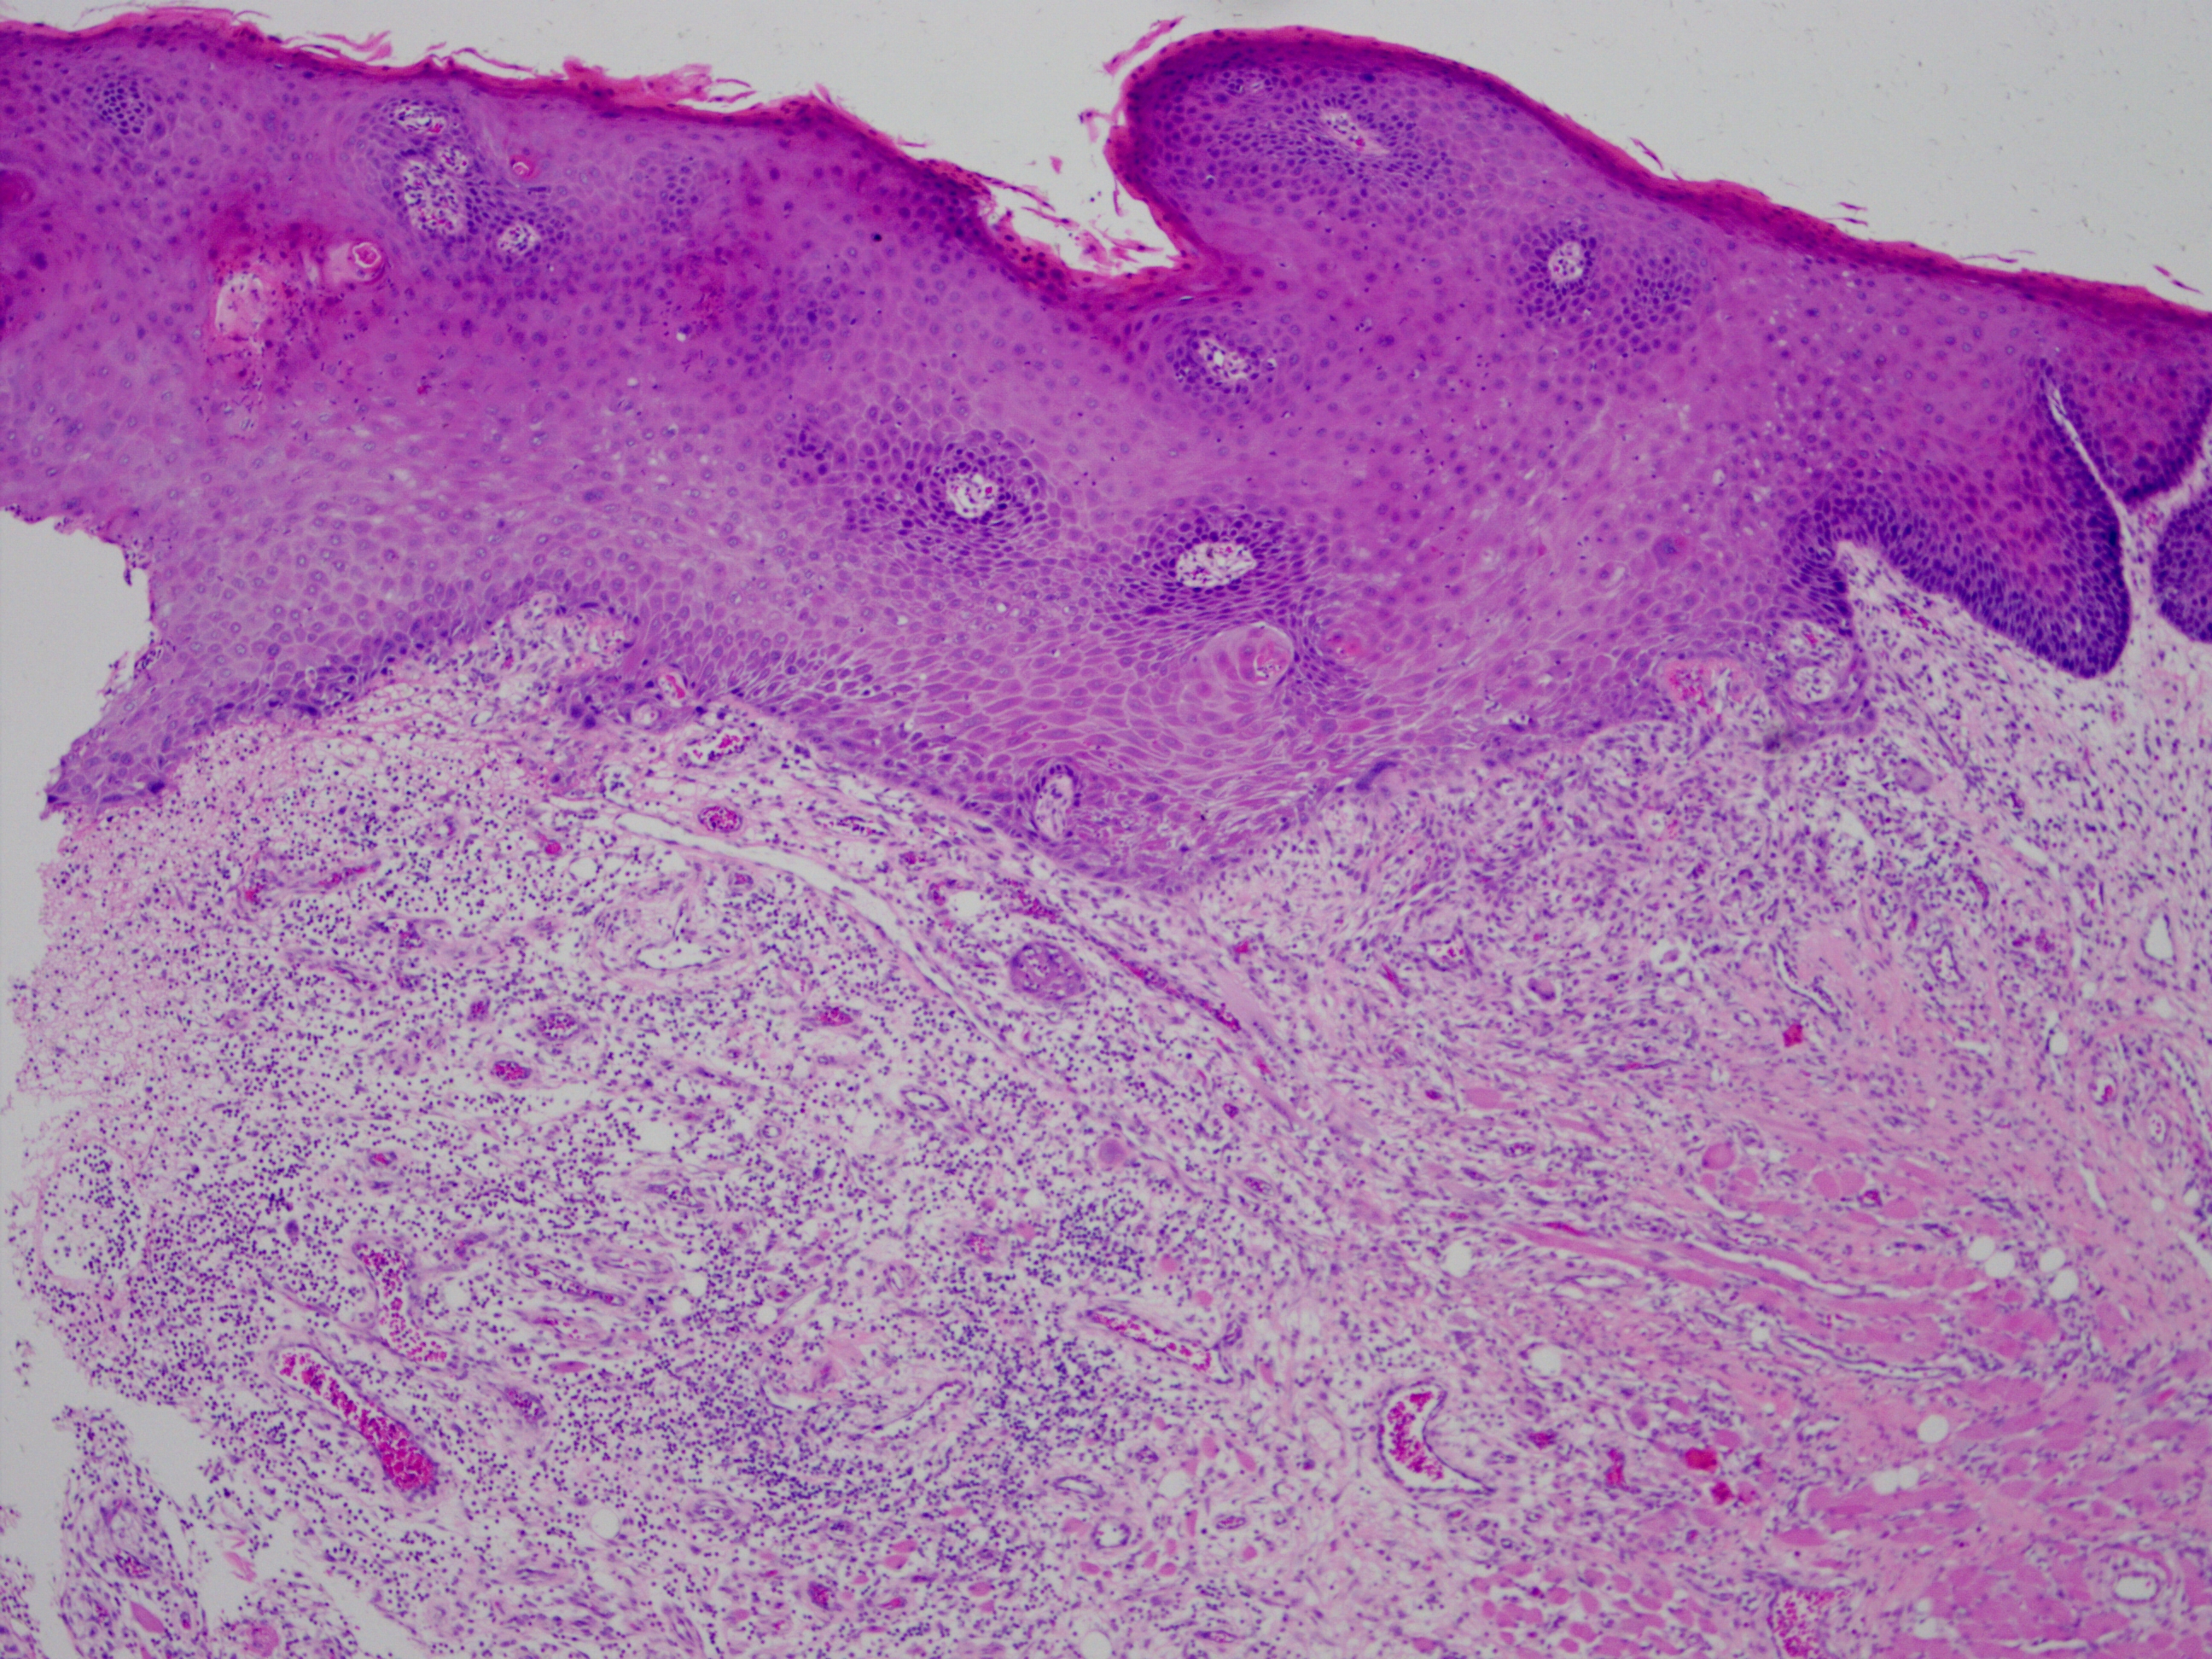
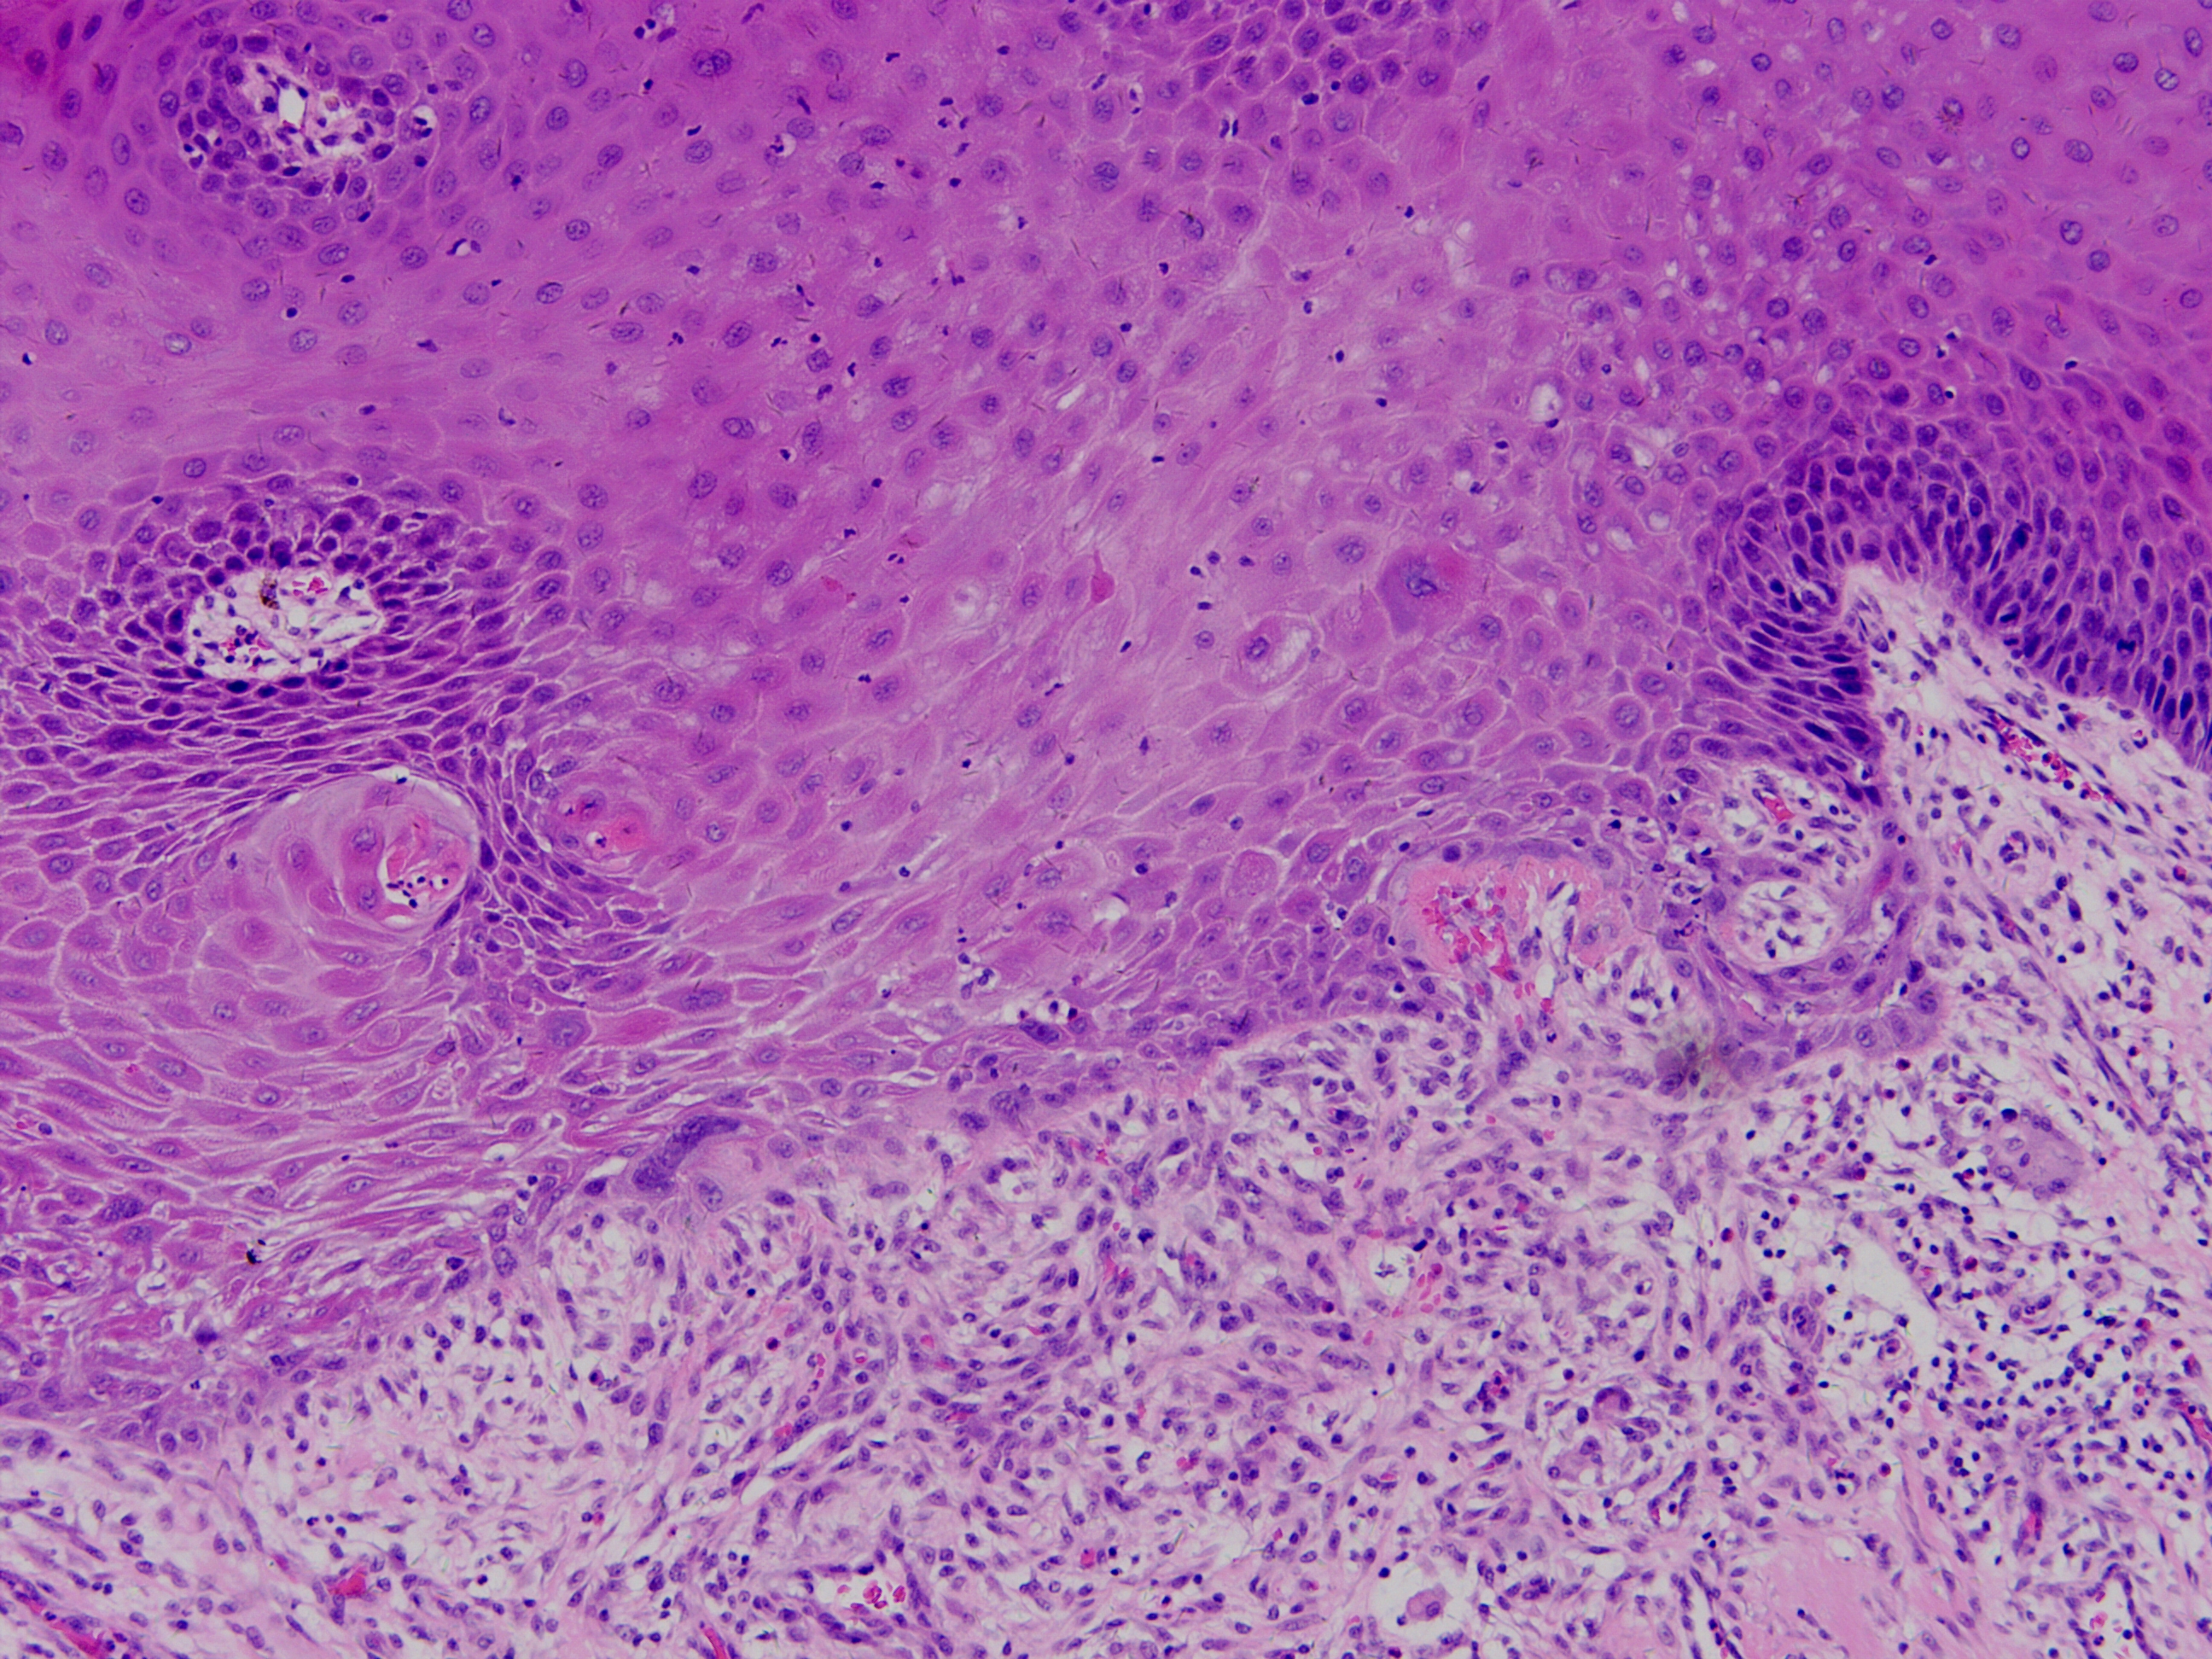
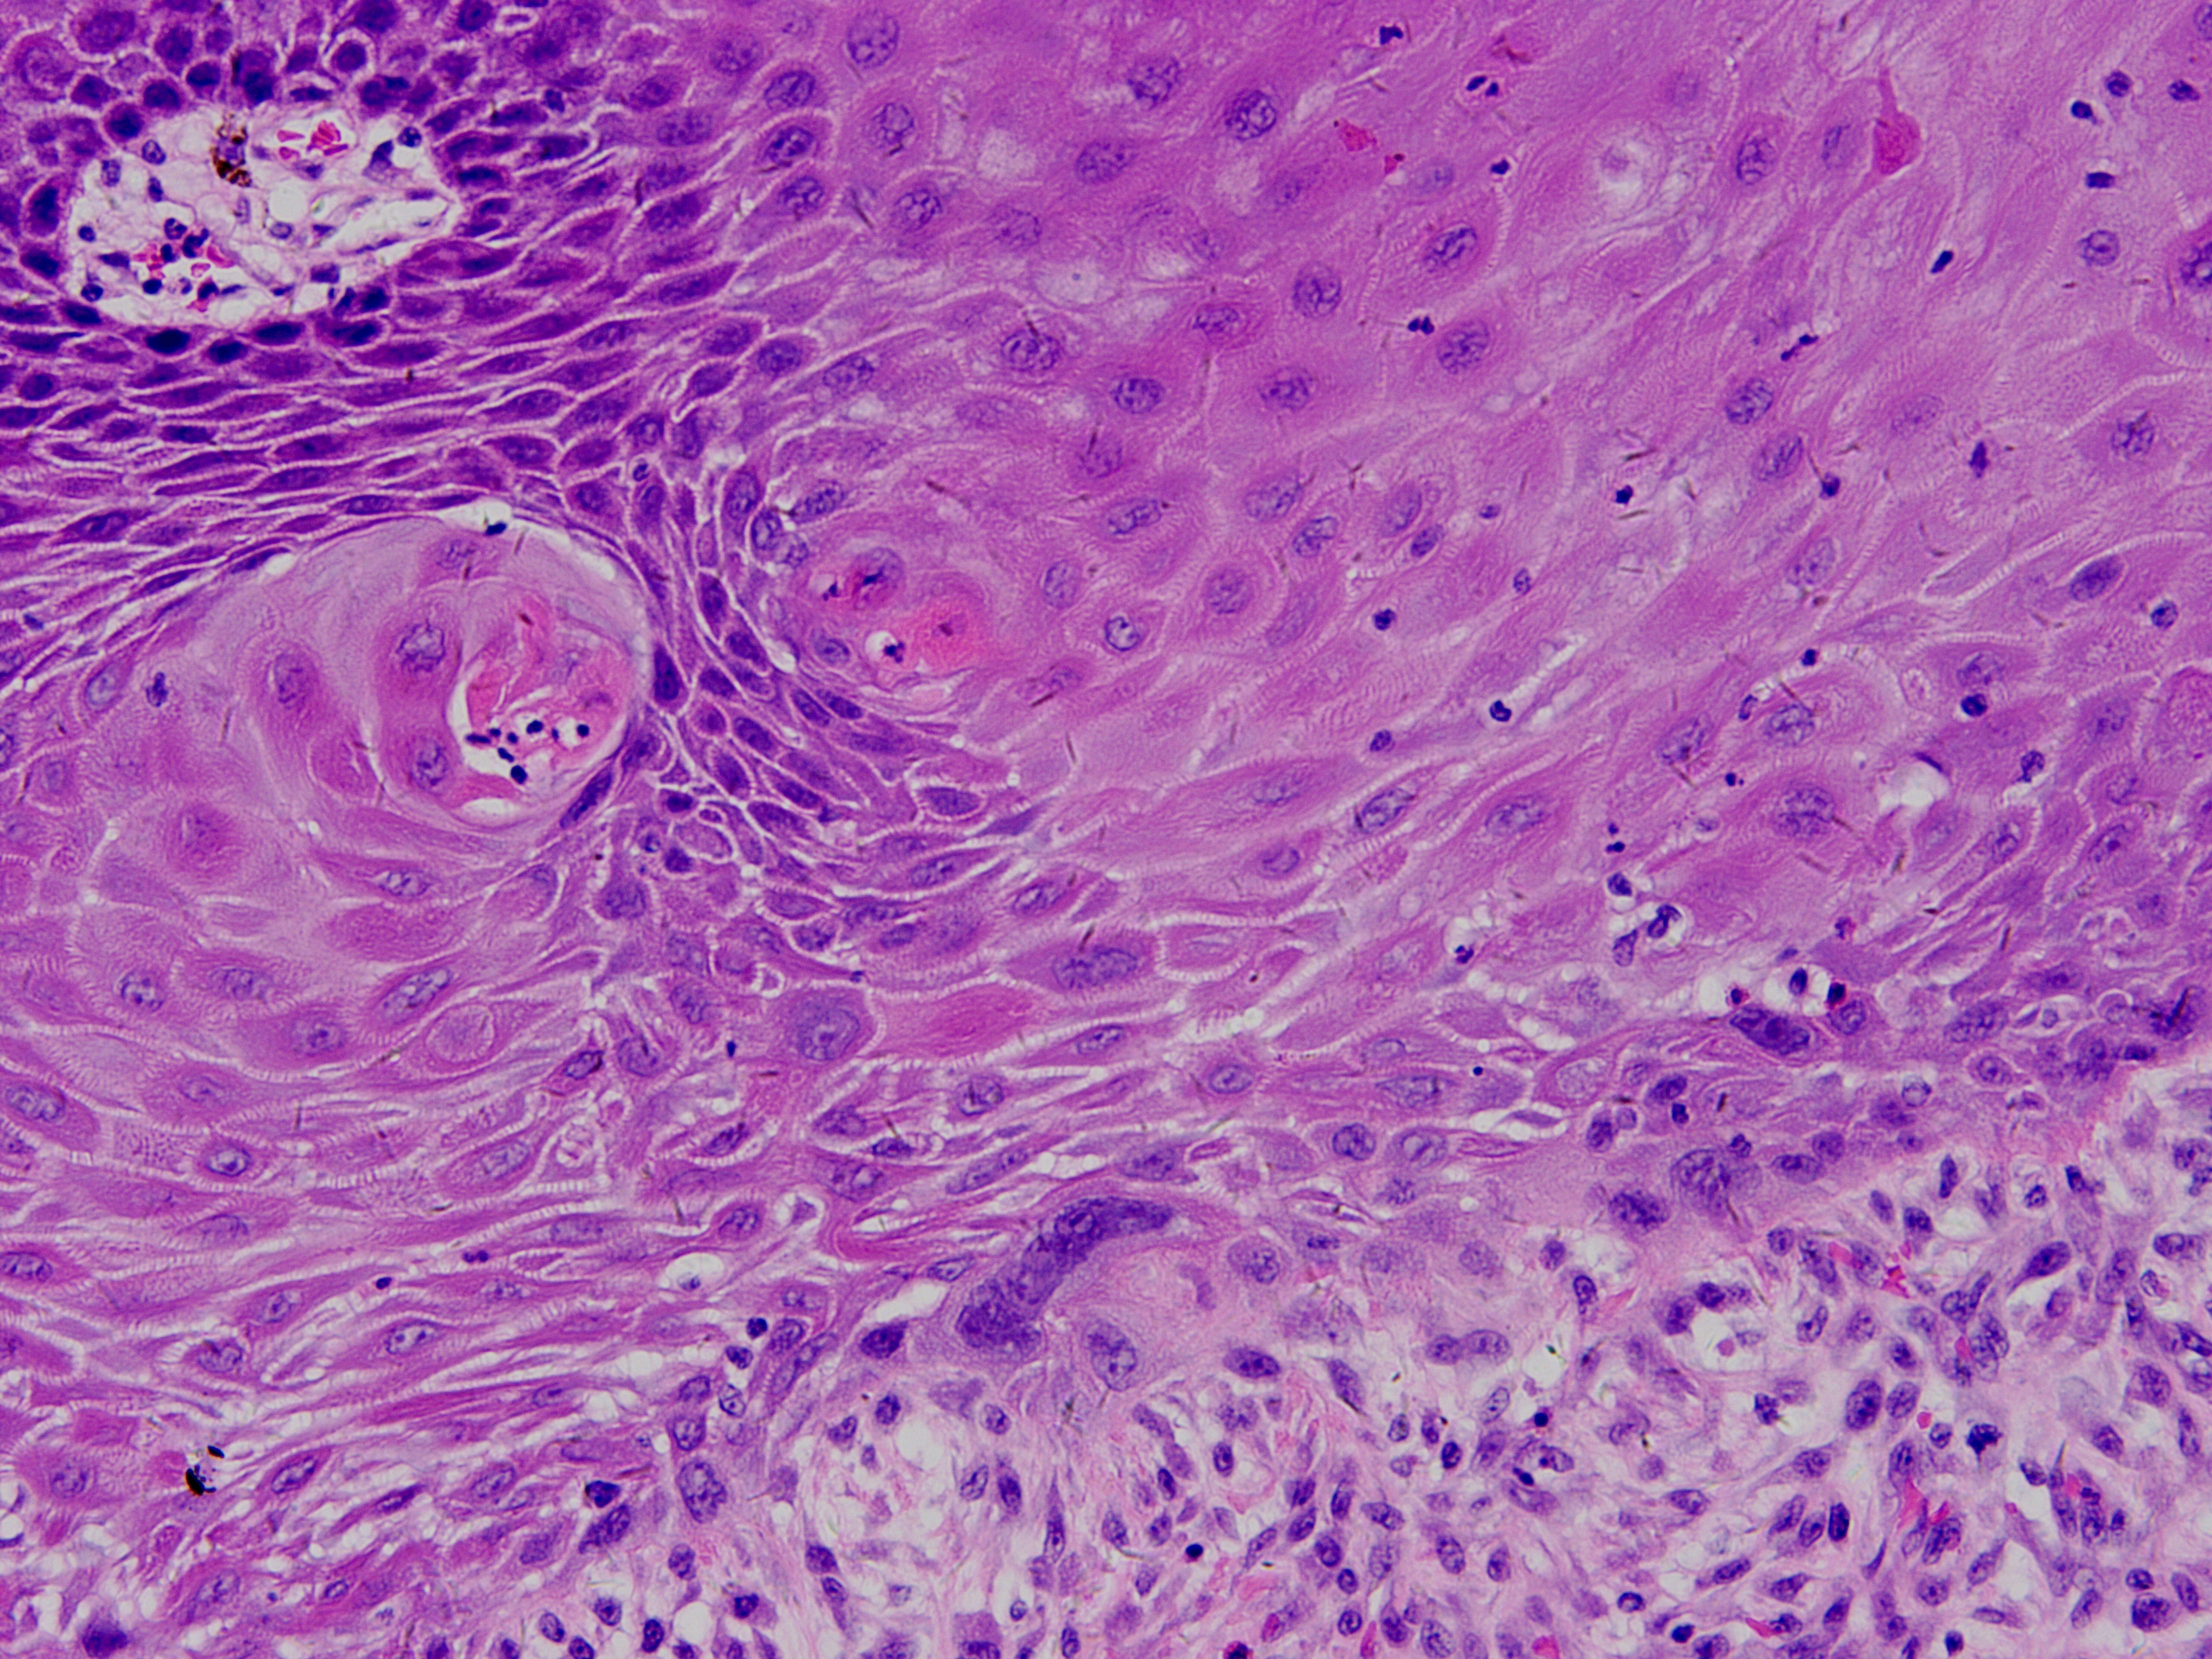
Light microscopy, hematoxylin and eosin stain, tissue from the tongue. In view is the lesion using 4x, 10x and 20x objectives, in that order.
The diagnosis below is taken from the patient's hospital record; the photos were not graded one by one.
The tumor was diagnosed as well differentiated squamous cell carcinoma of the tongue.